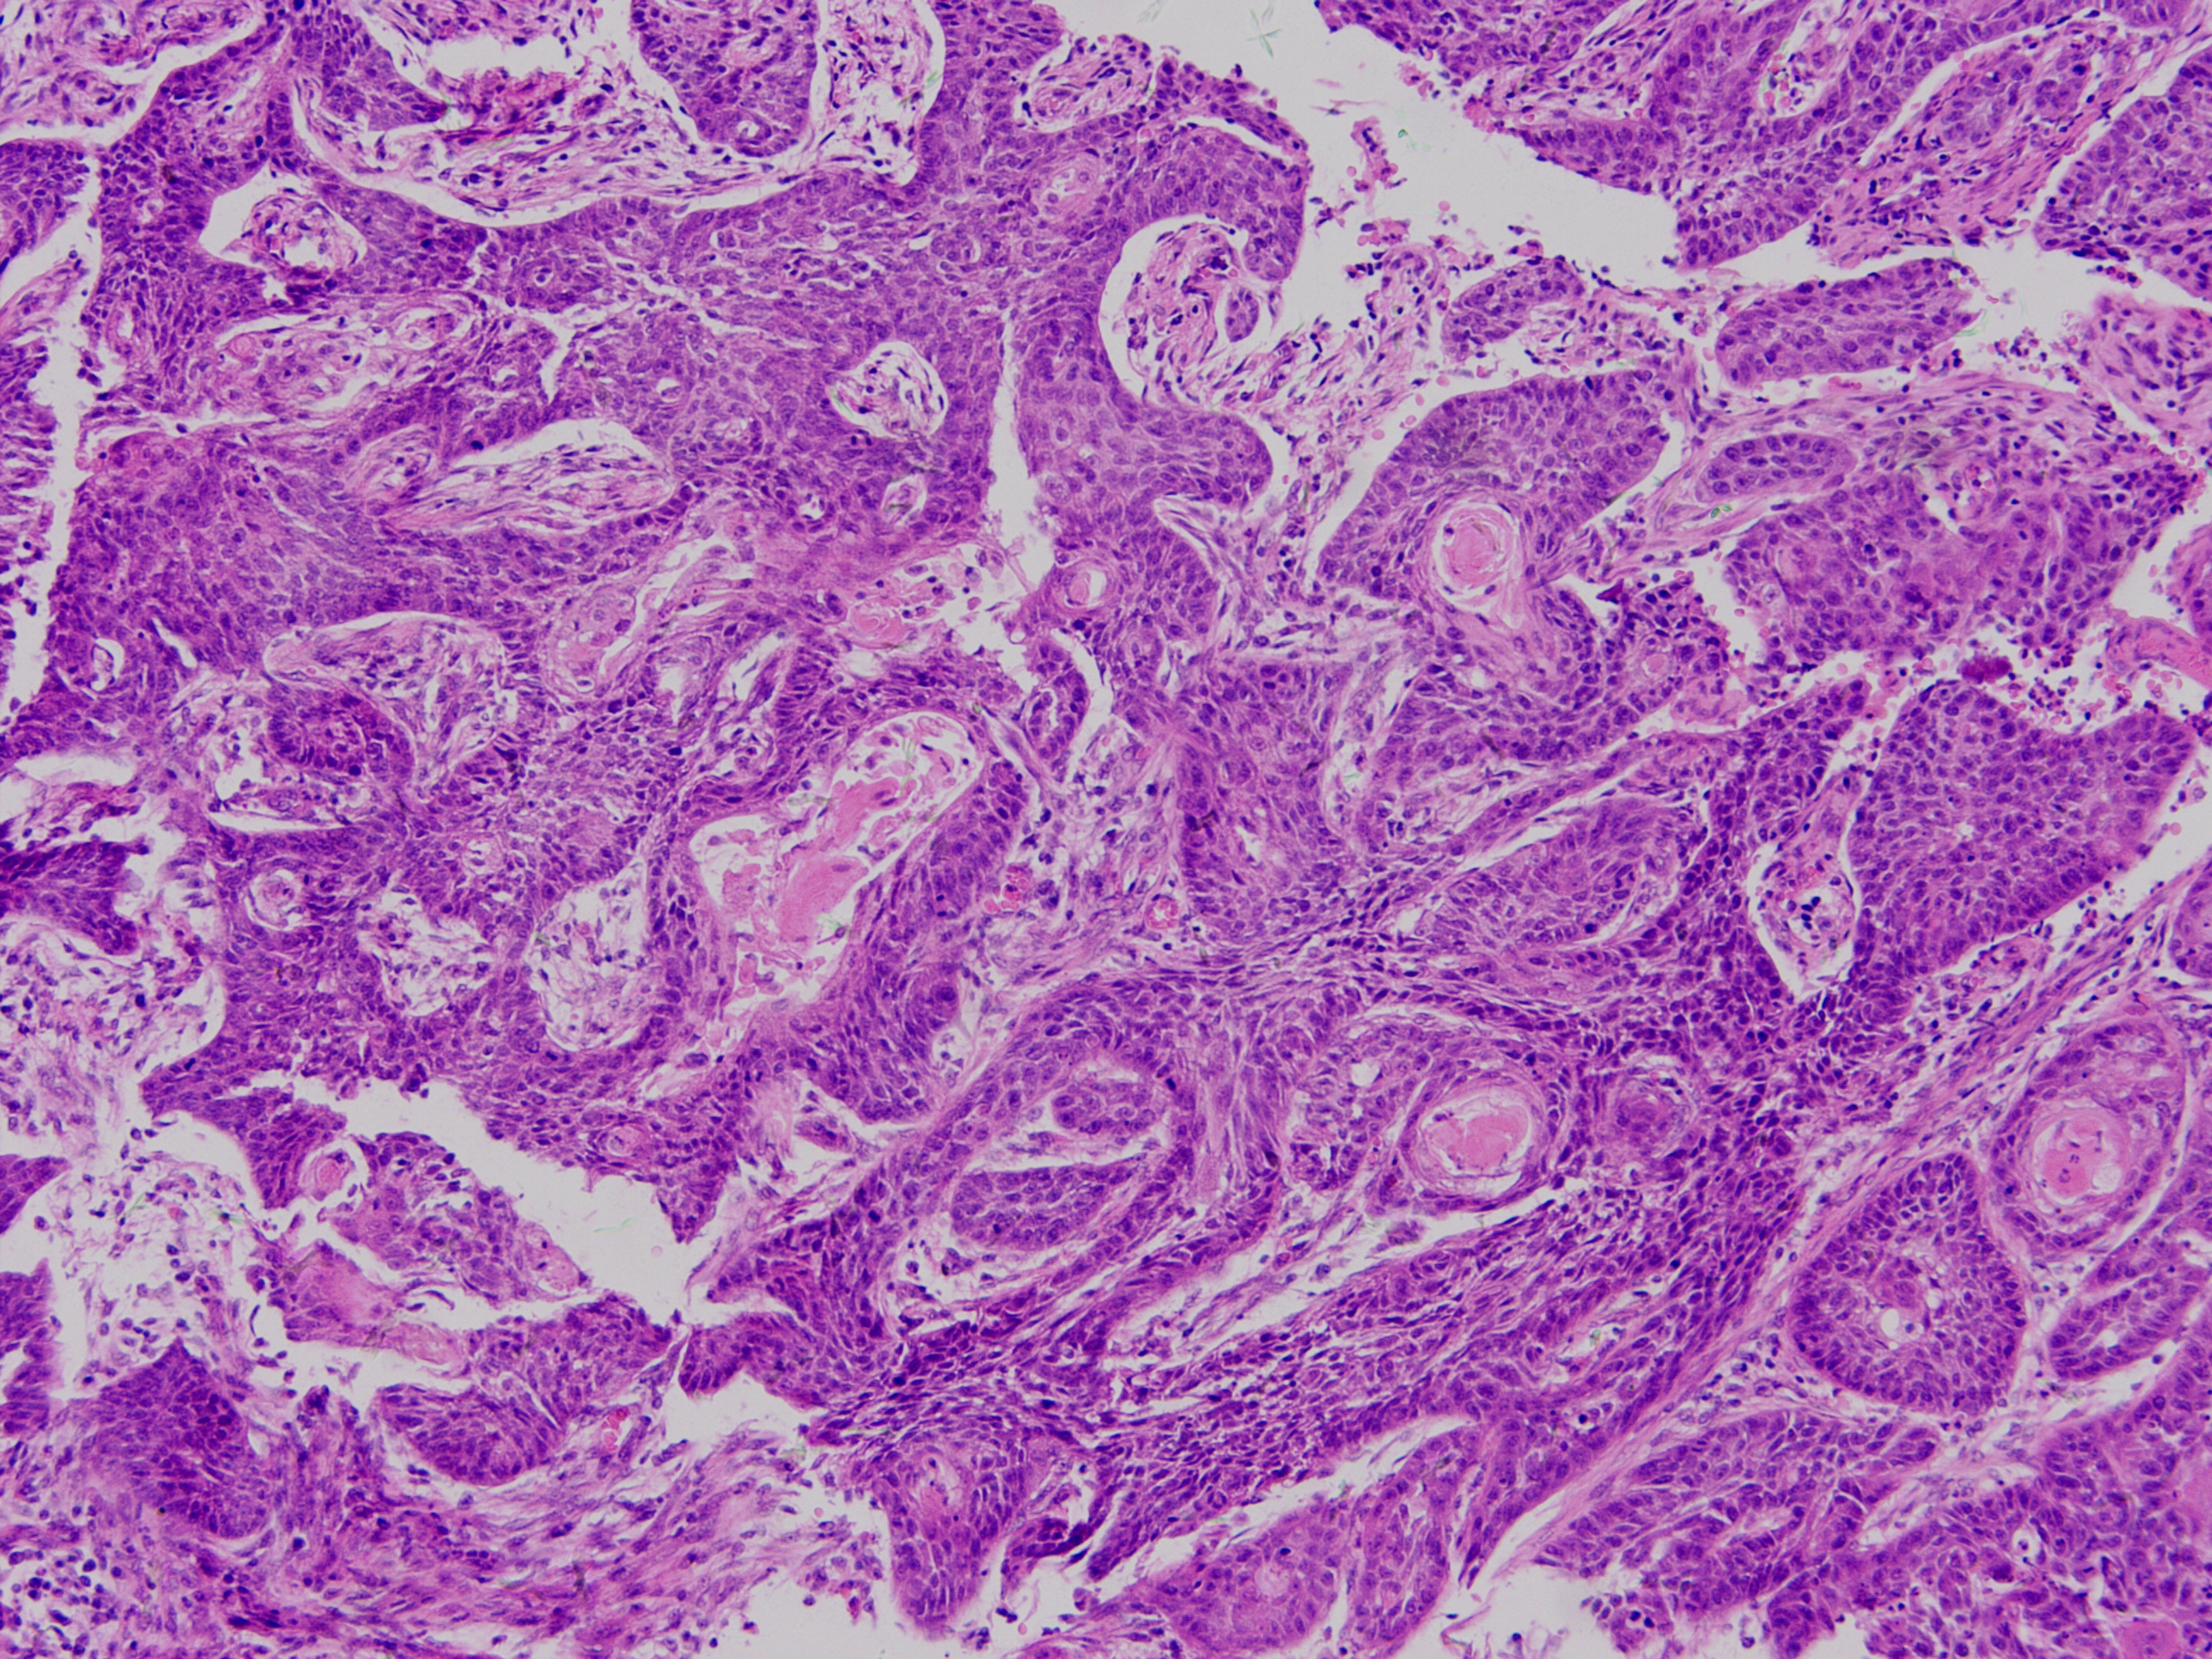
(H&E, ×100)
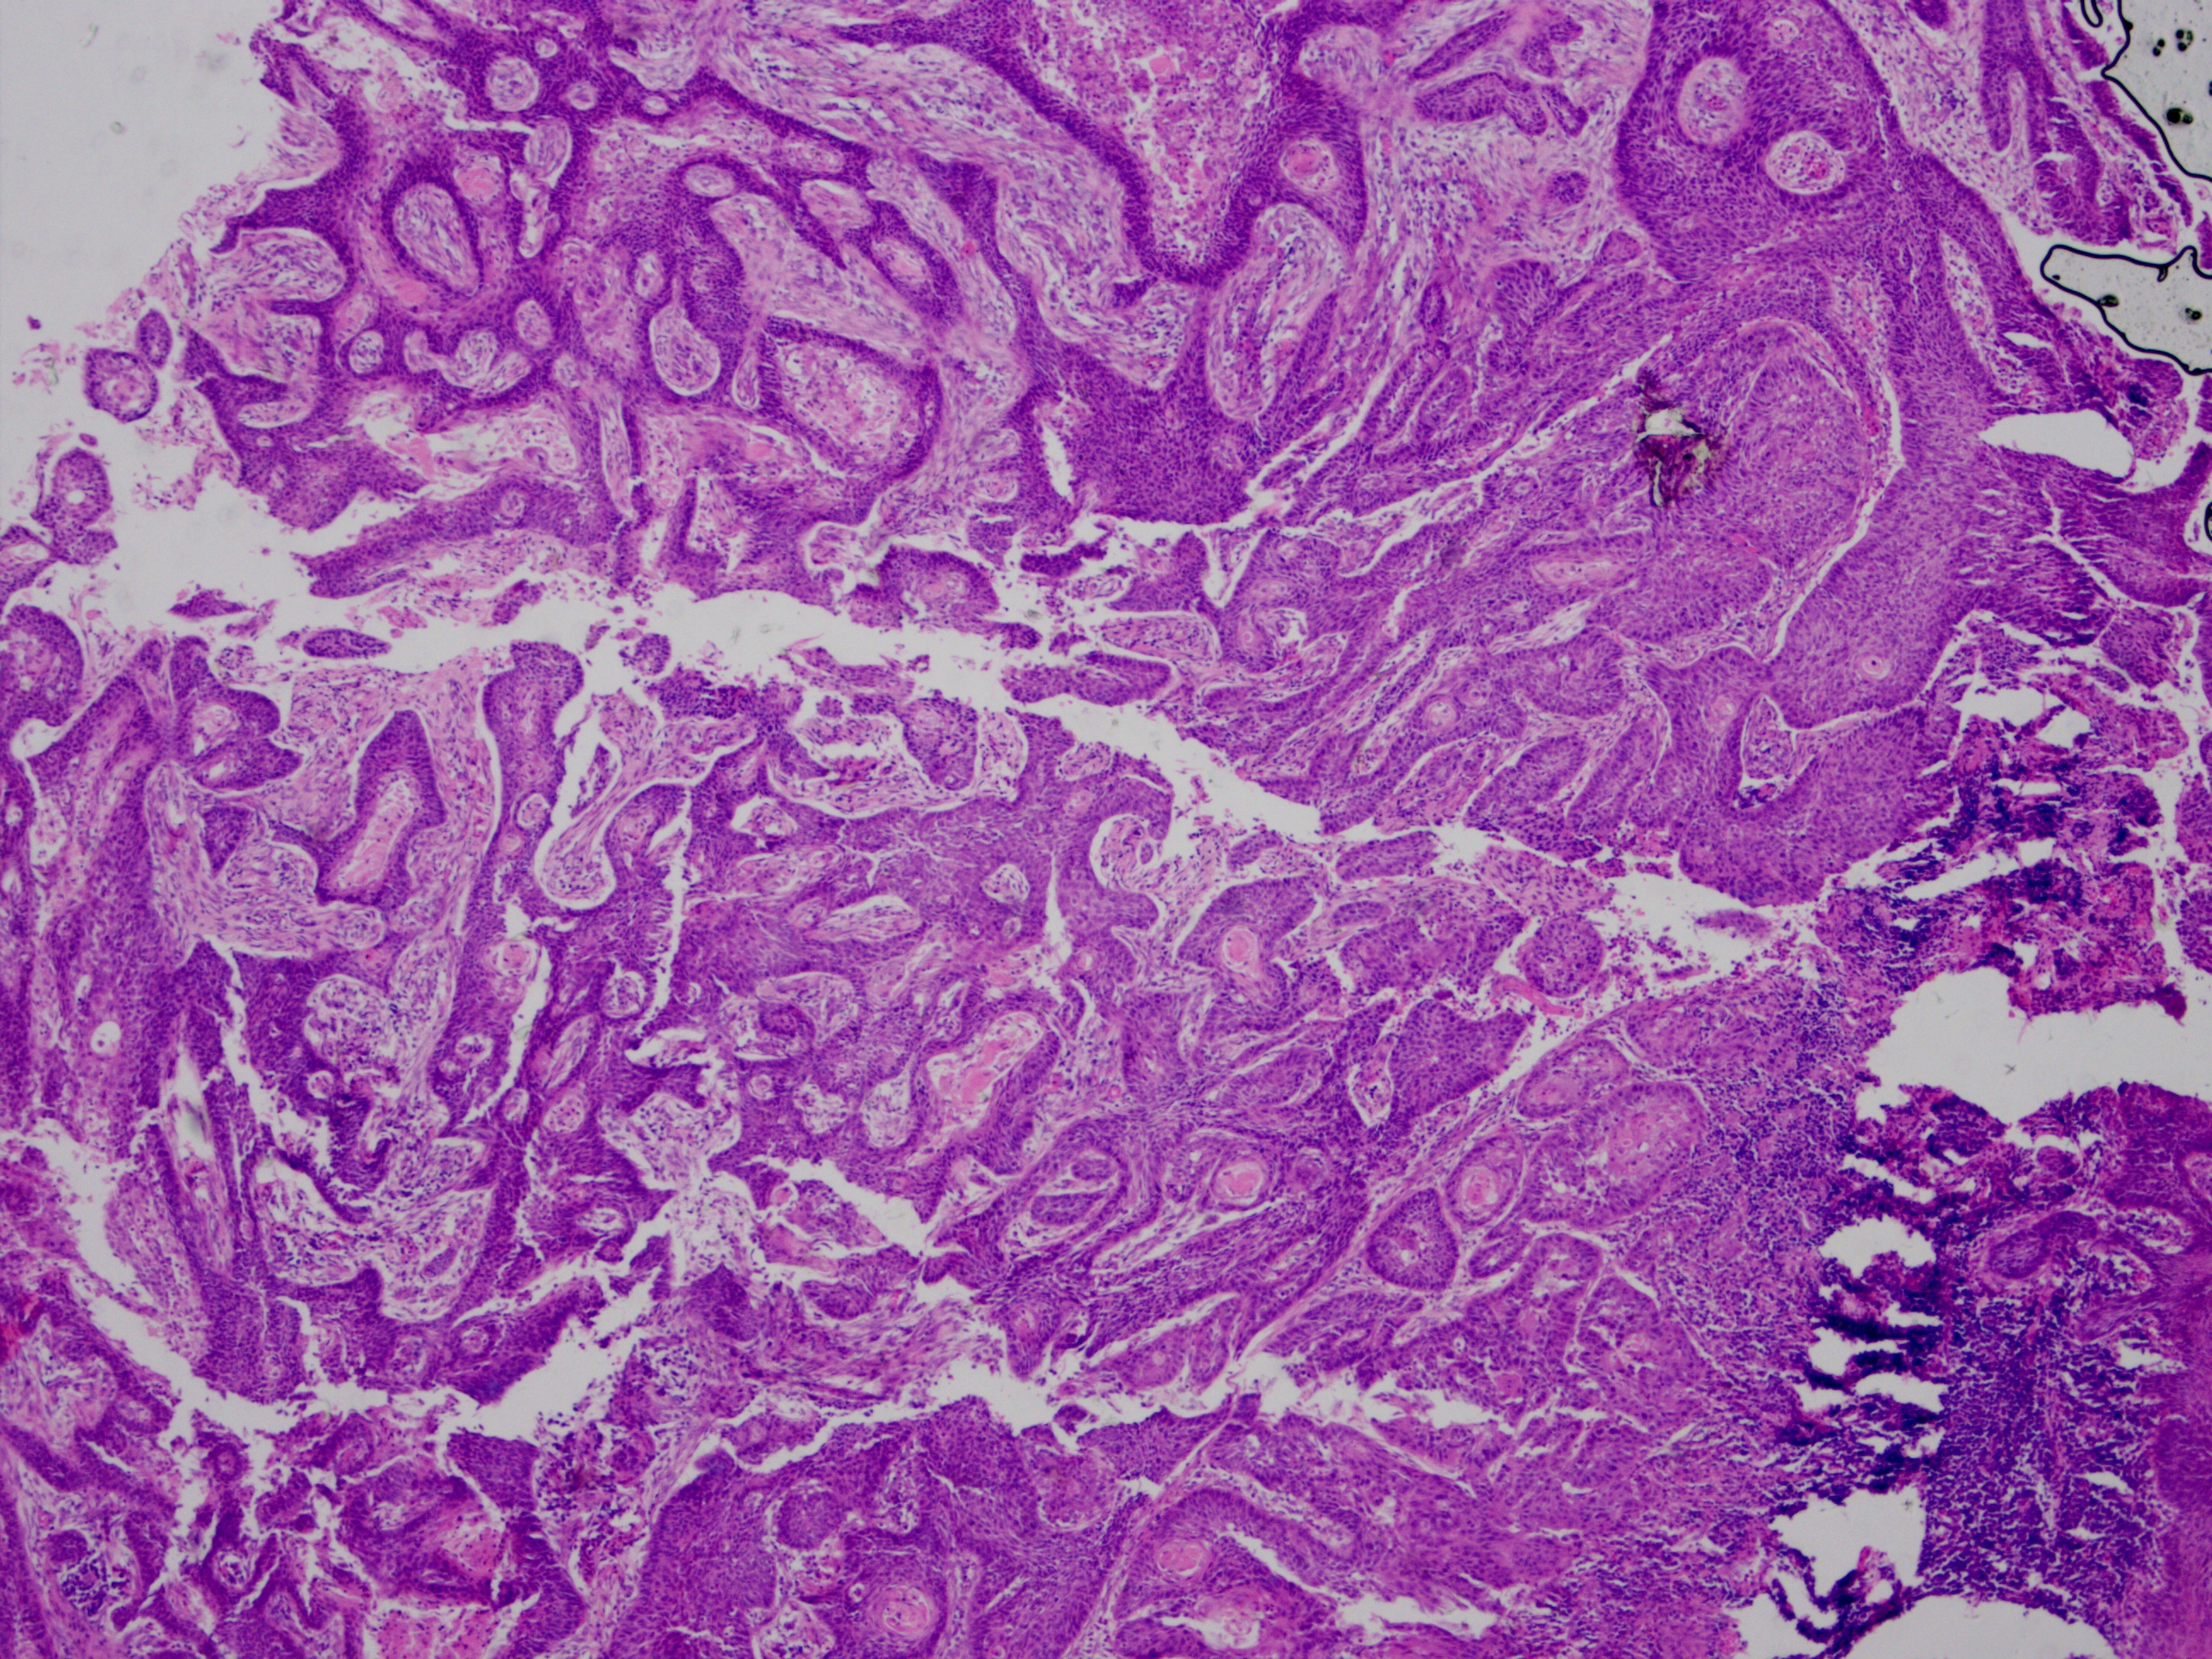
(H&E, ×40)
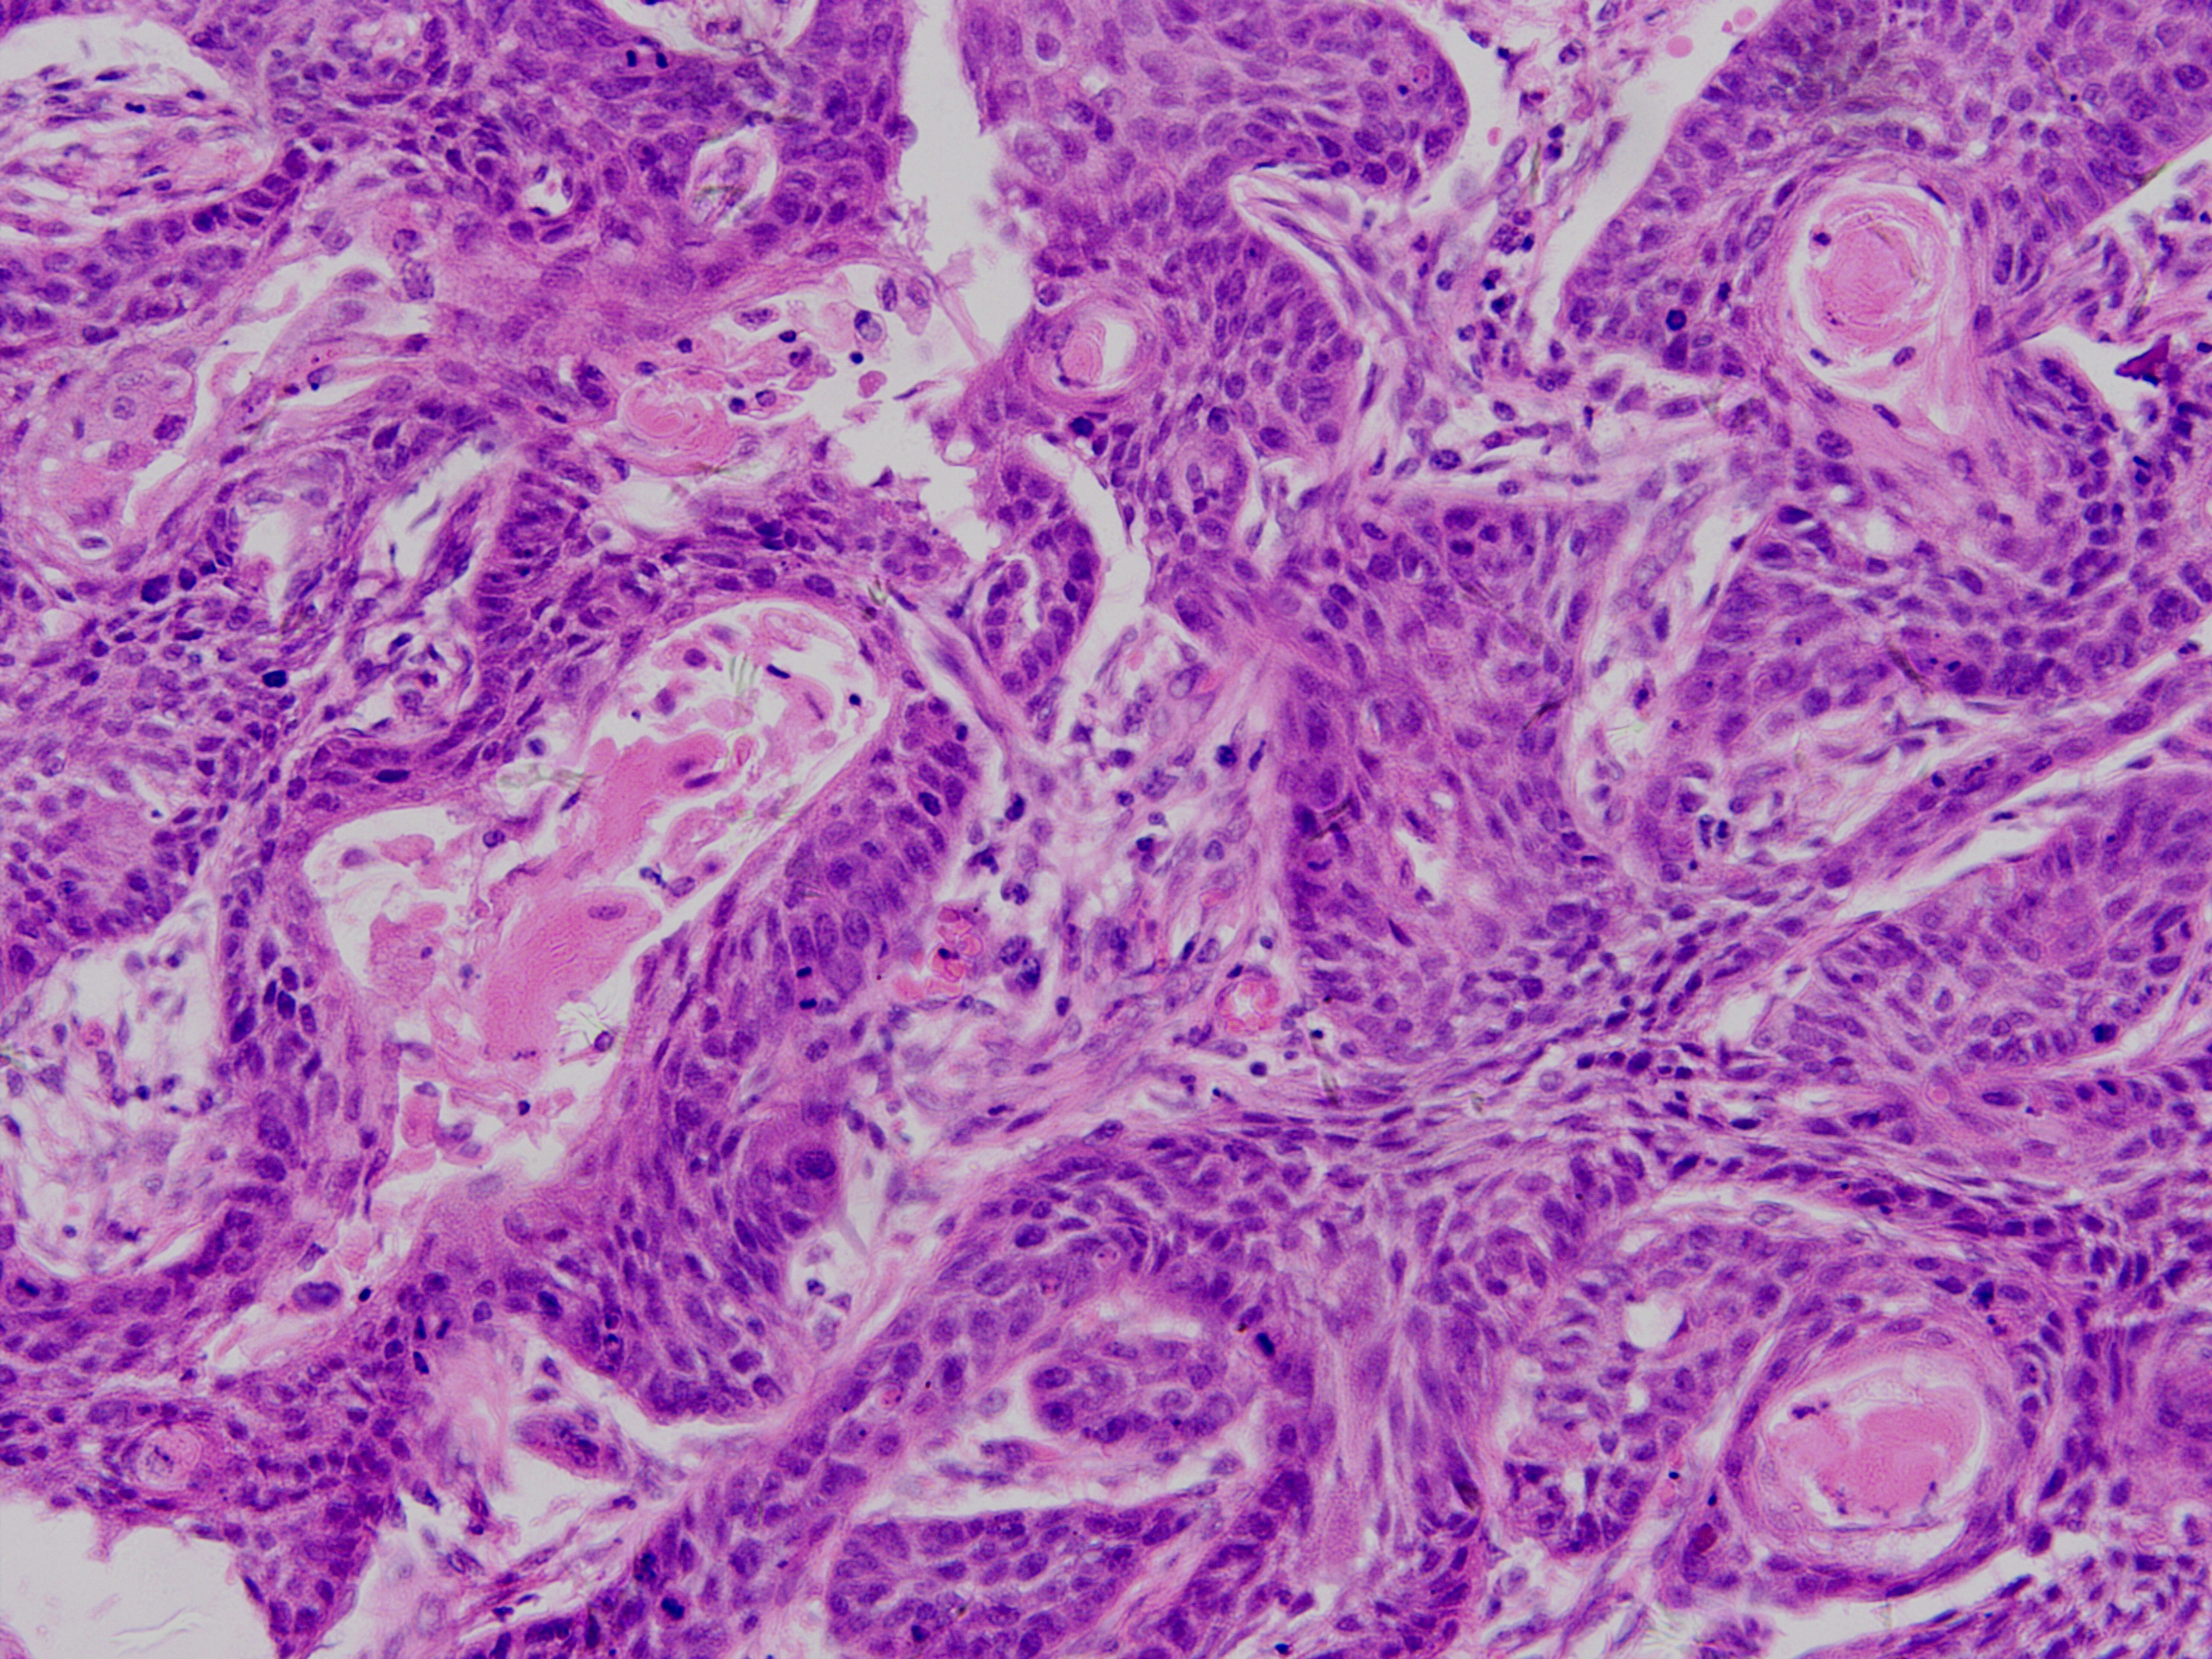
(H&E, ×200)
Light microscopy, hematoxylin and eosin stain, tissue from the floor of the mouth. In view is the tumor core.
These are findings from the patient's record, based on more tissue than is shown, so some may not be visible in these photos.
Diagnosis: oral squamous cell carcinoma
Histologic grade: moderately differentiated
Perineural invasion: not recorded
Vascular invasion: not recorded
Lymph node metastasis: not recorded
Resection margin: clear of tumor